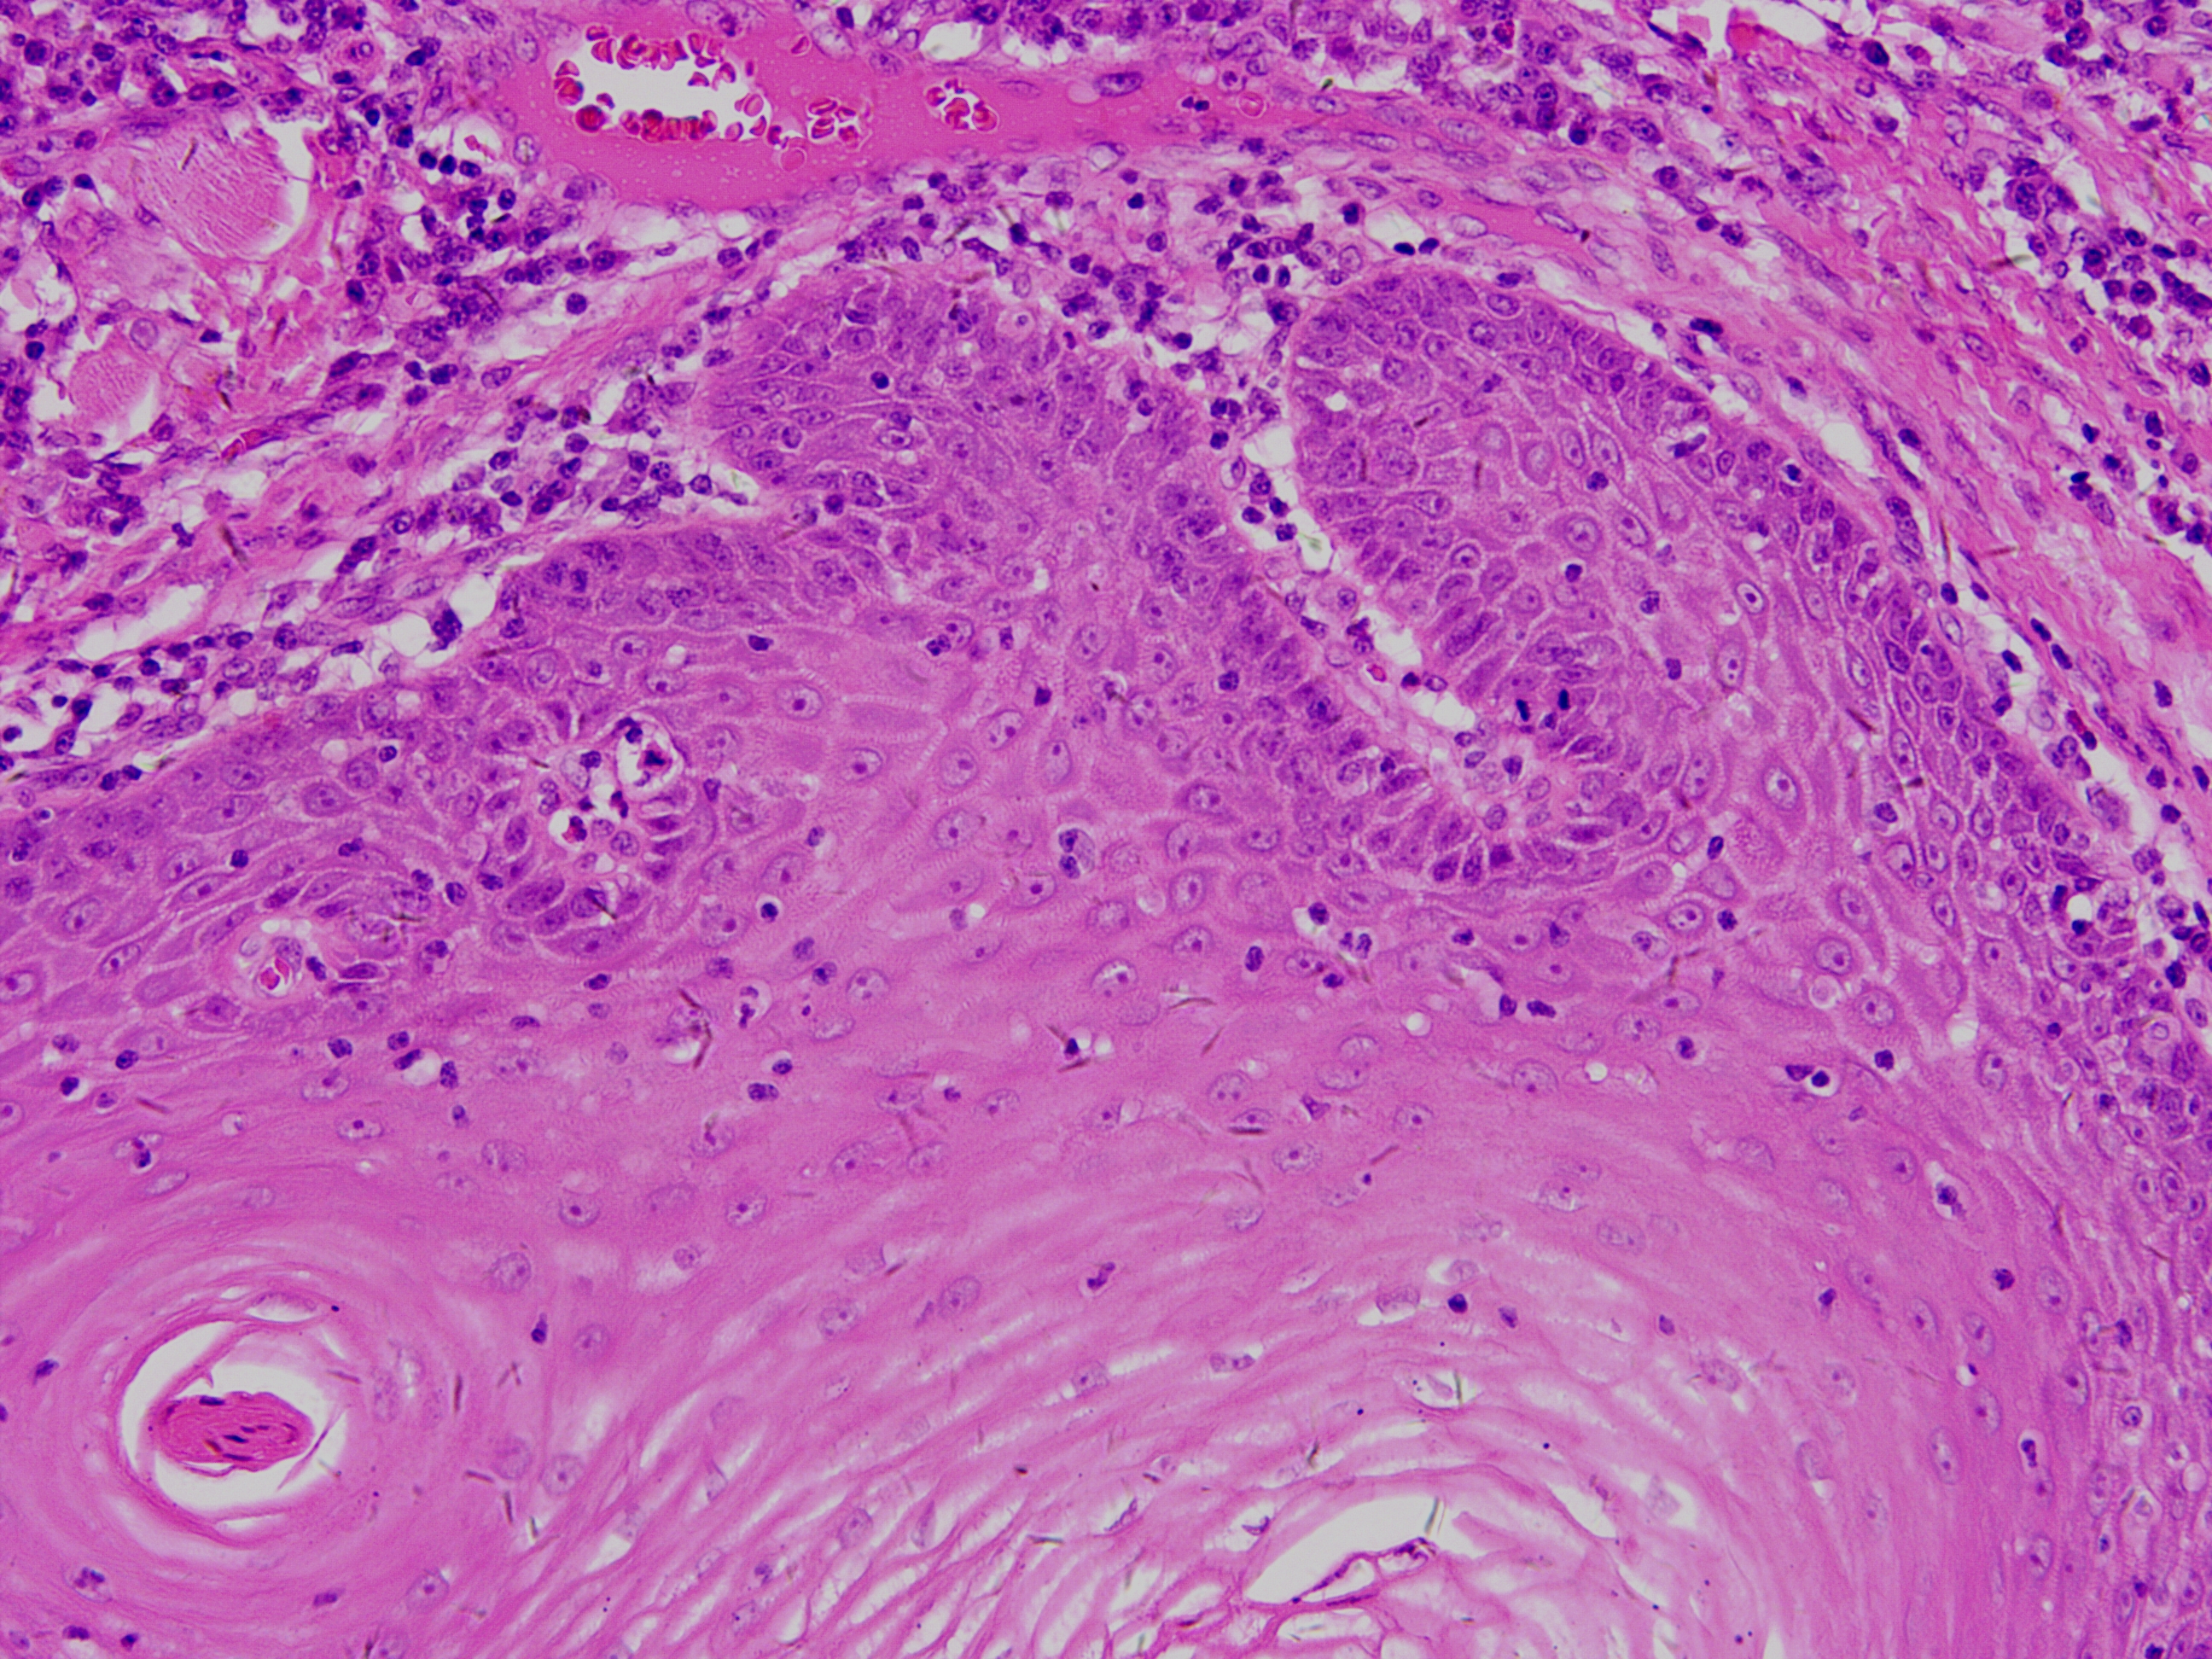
View 1: ×200.
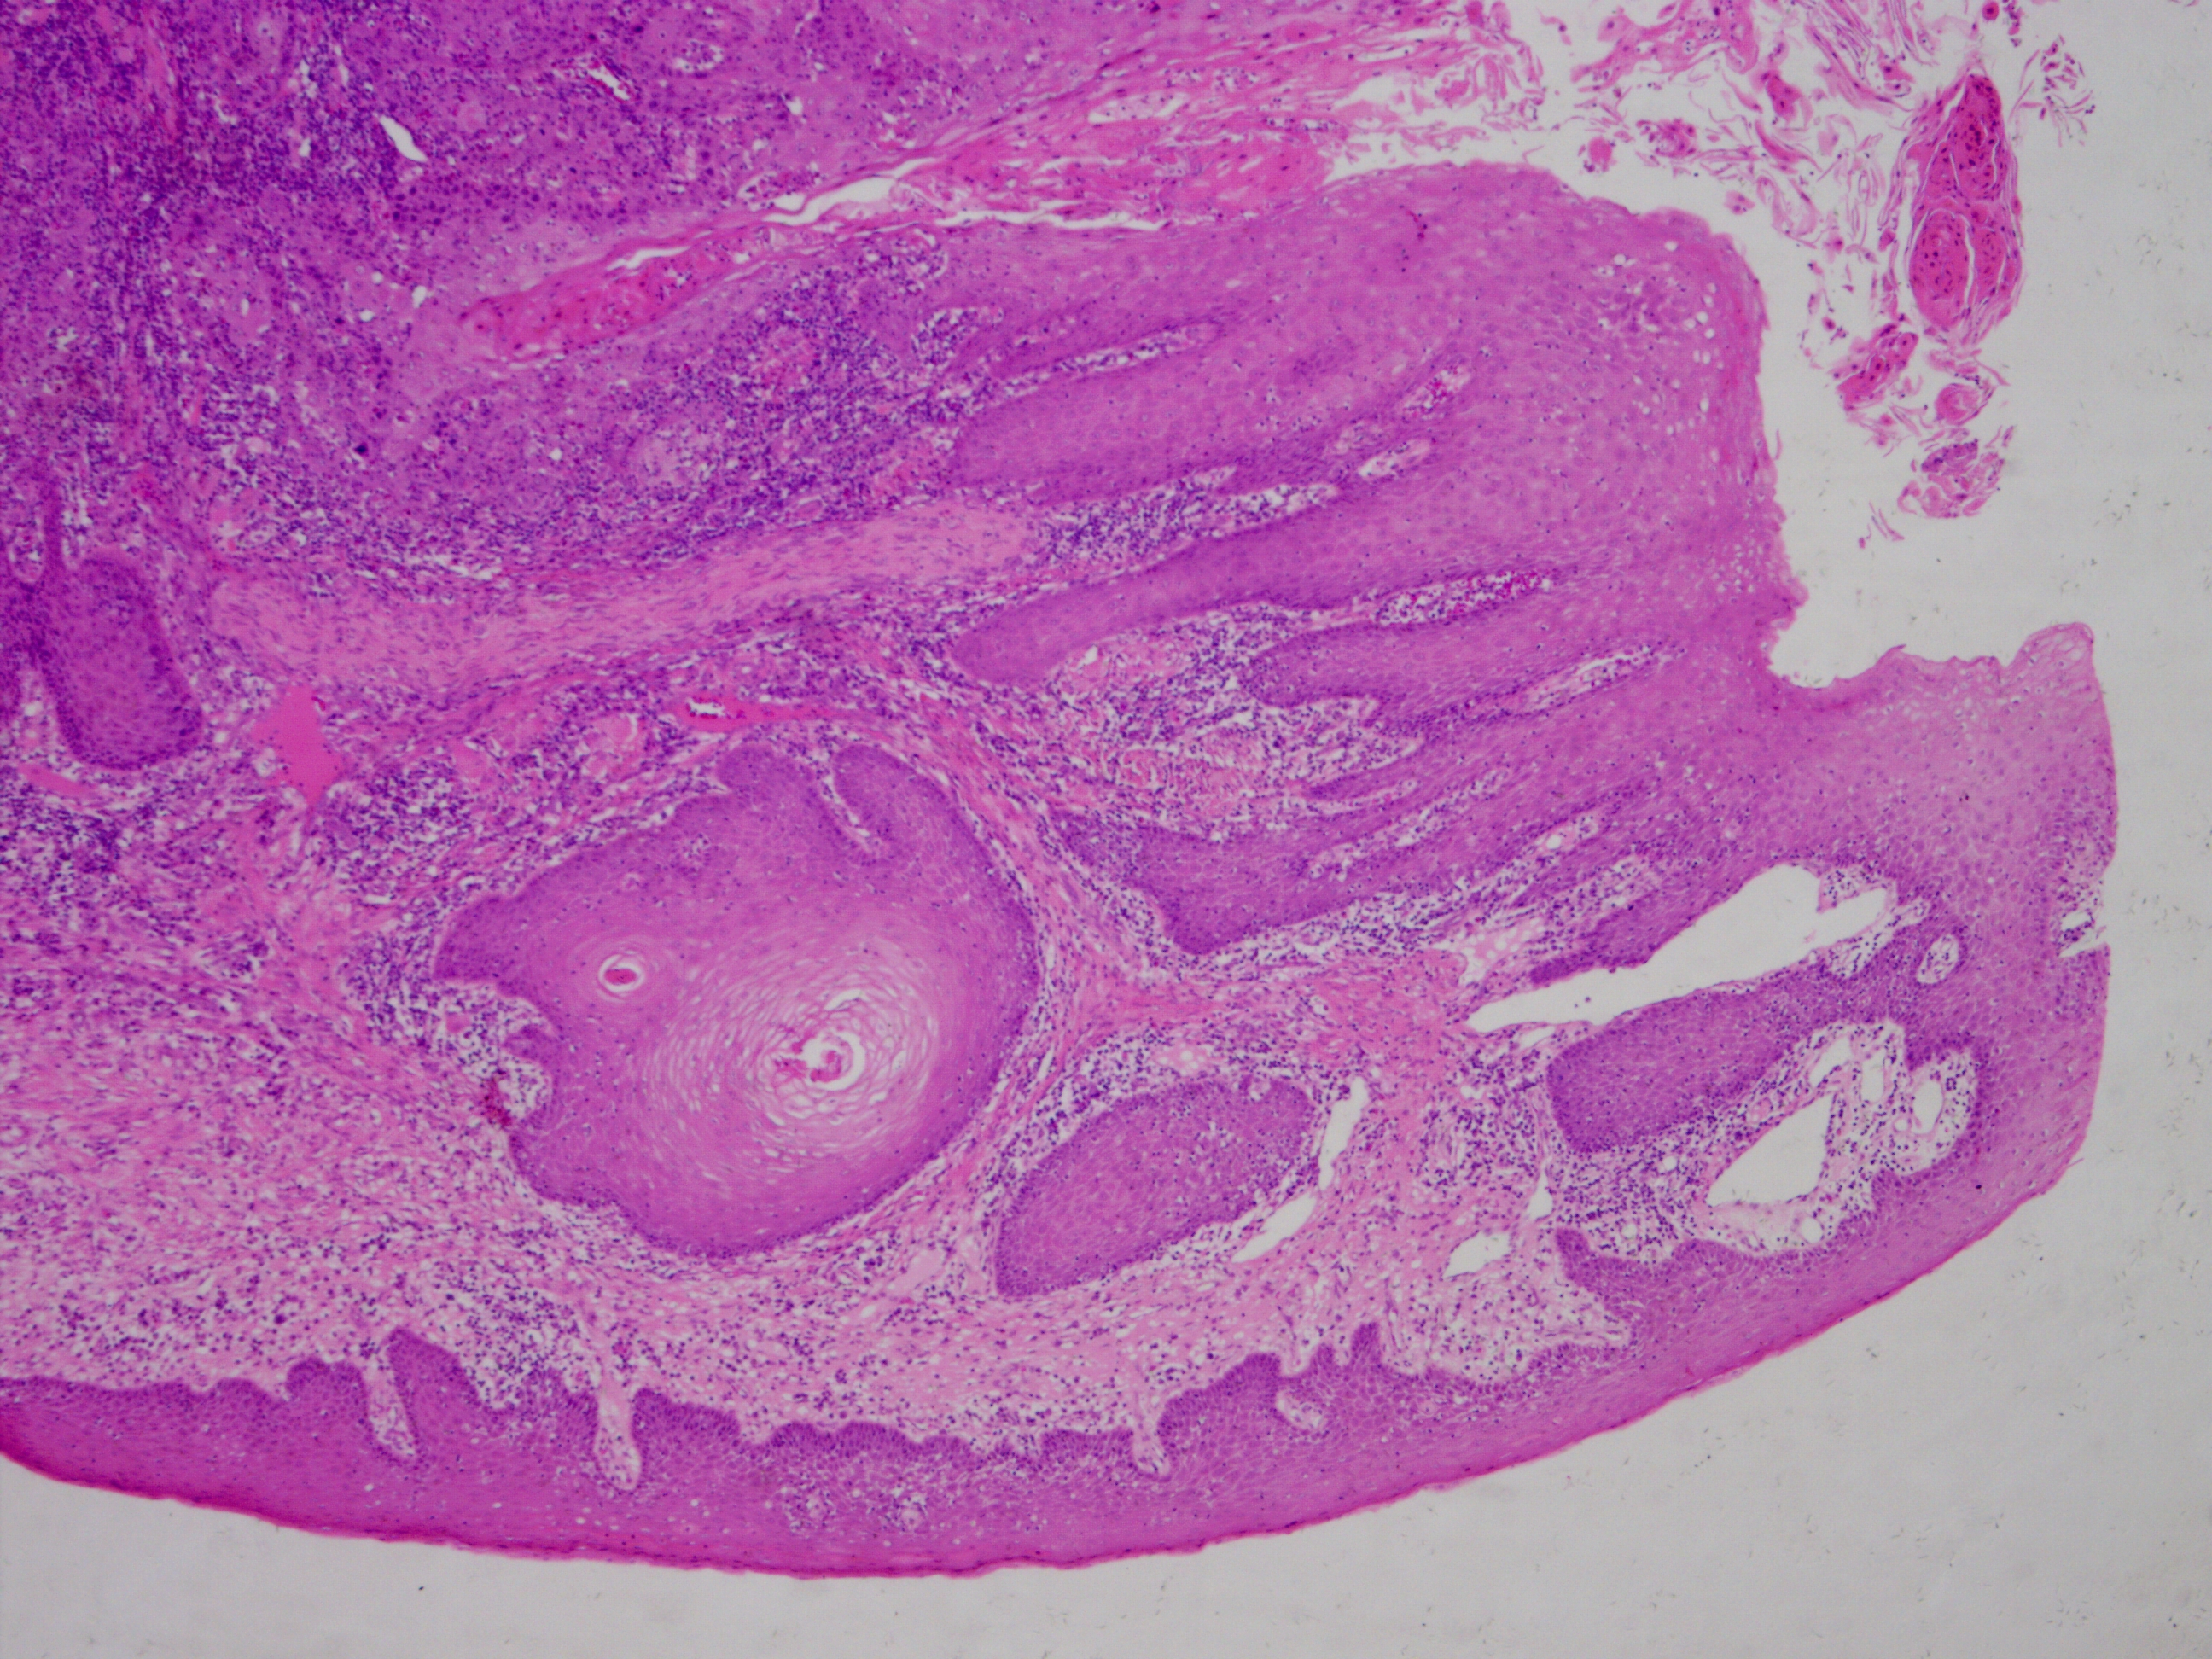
View 2: ×40.
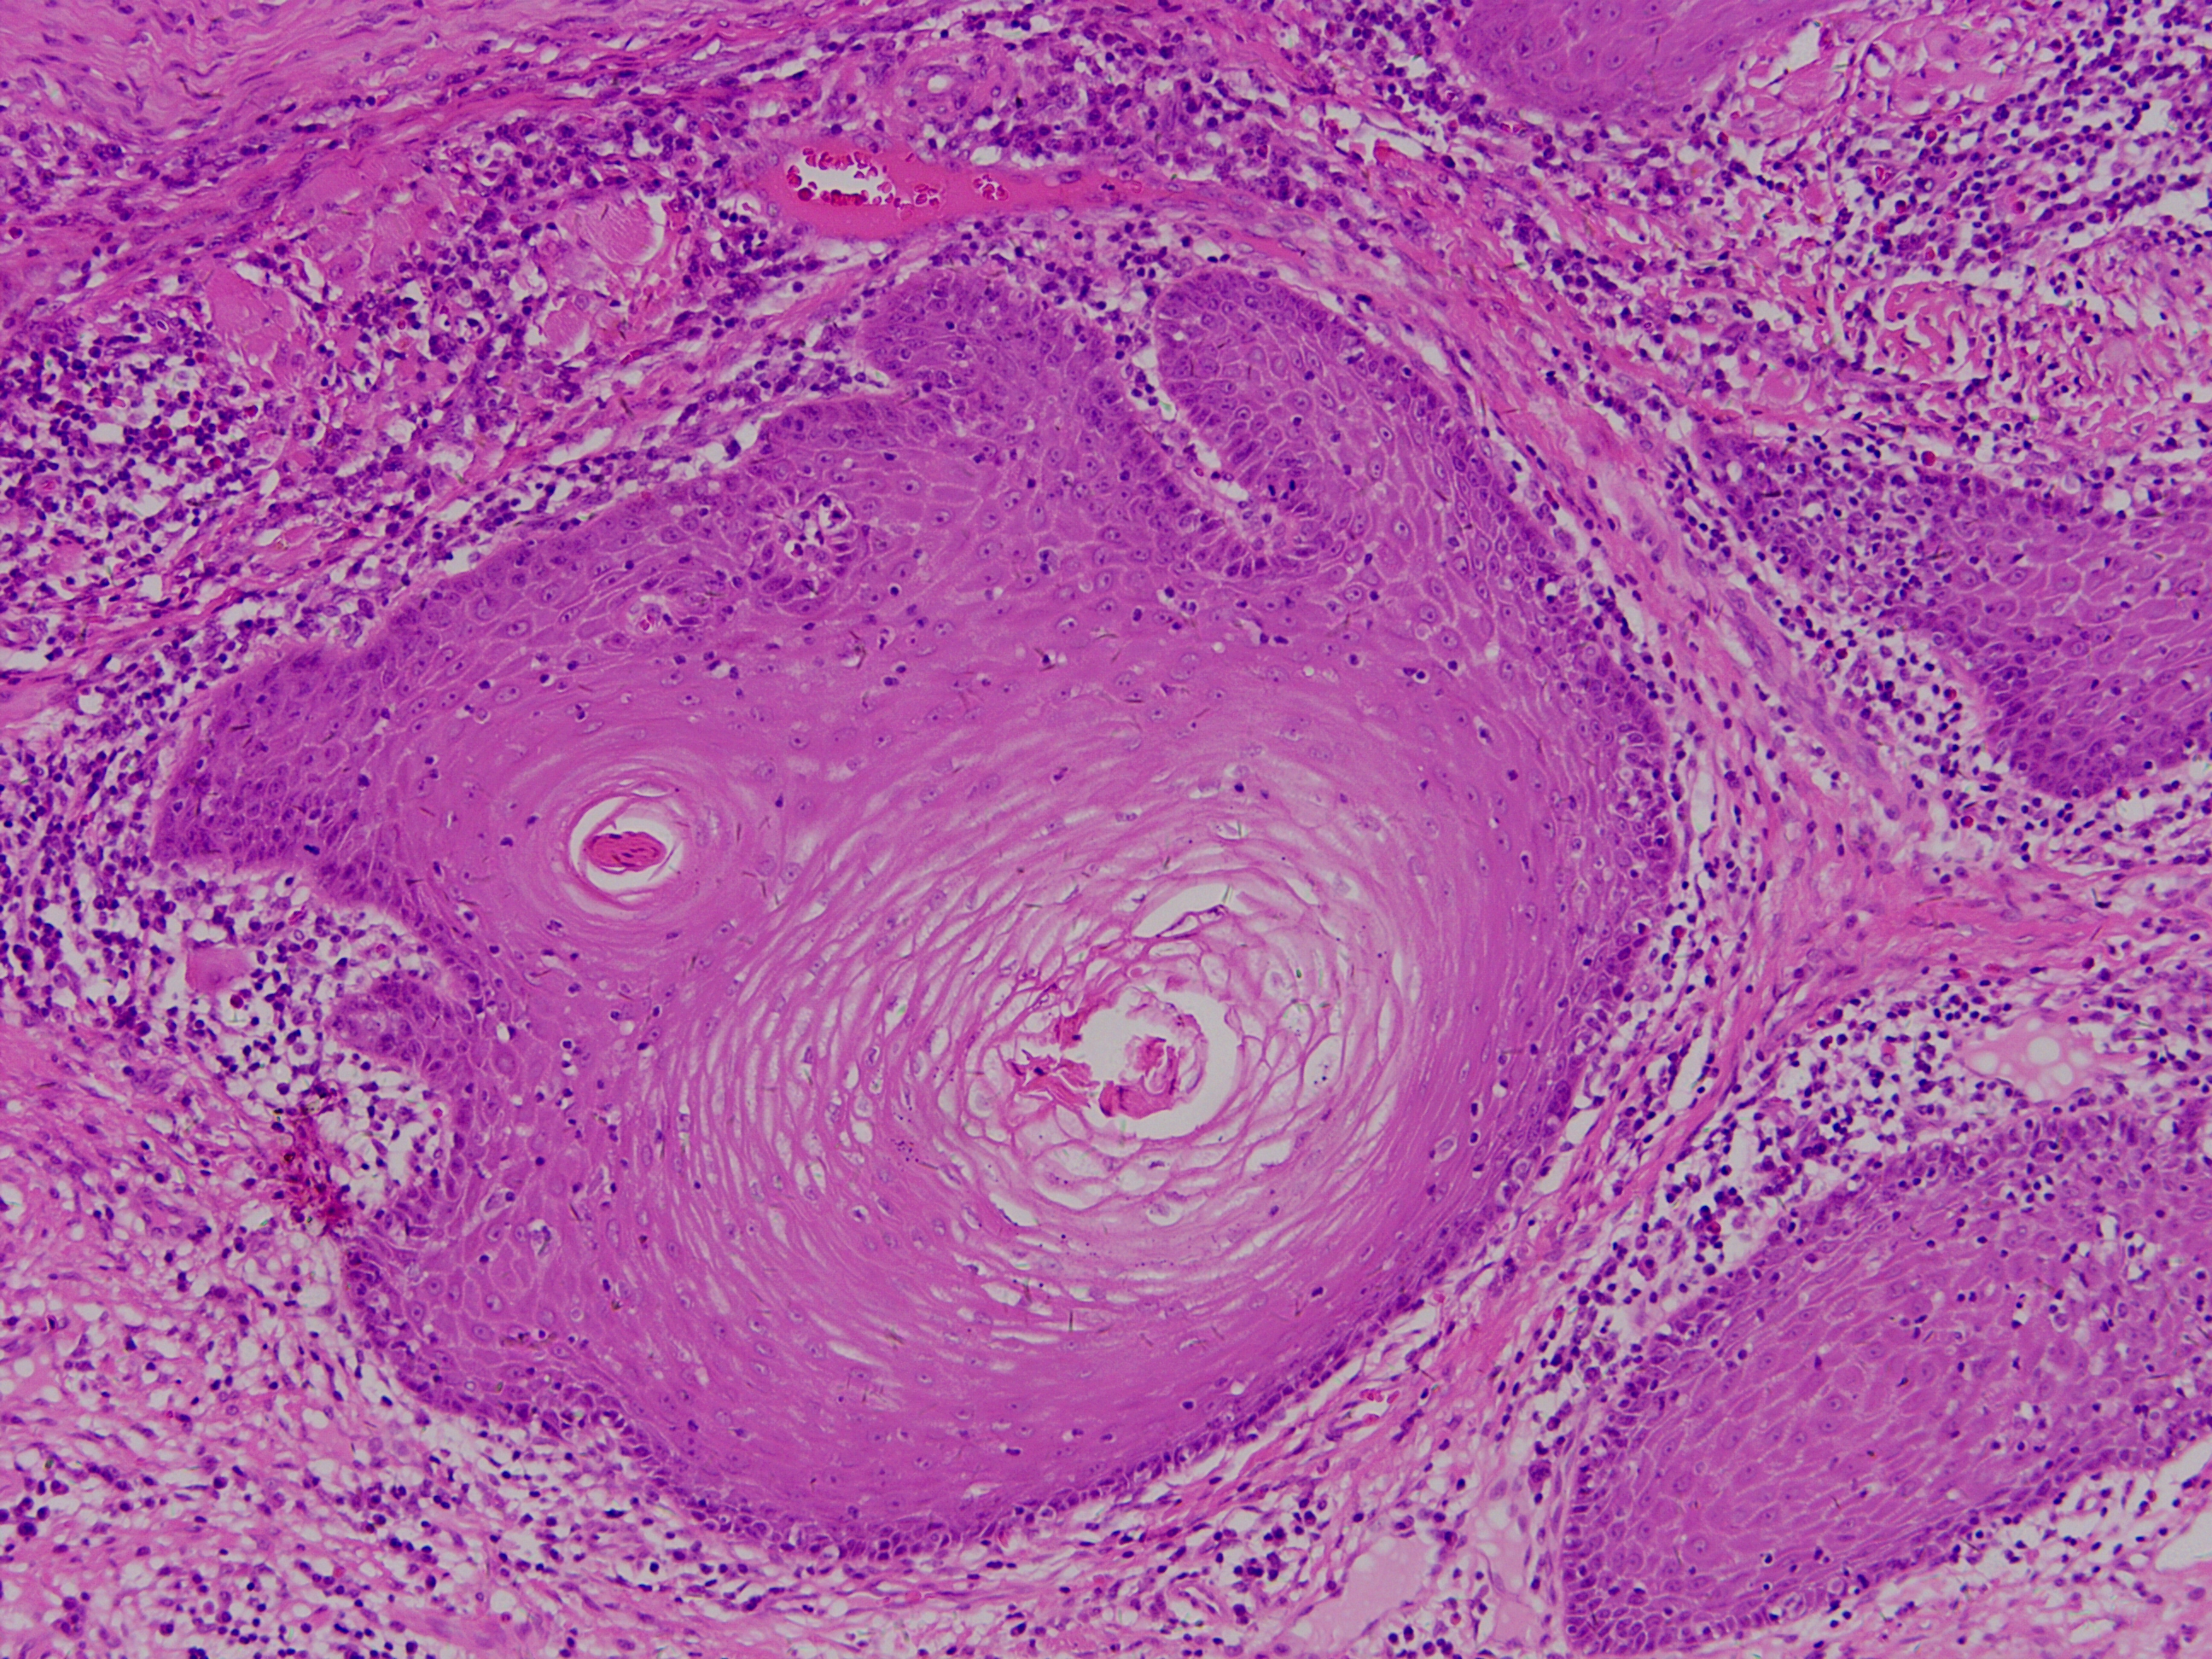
View 3: ×100.
H&E-stained tissue from a patient who had surgery for a lesion of the tongue. The photos show the lesion.
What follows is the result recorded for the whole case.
The recorded diagnosis is oral squamous cell carcinoma, moderately differentiated.